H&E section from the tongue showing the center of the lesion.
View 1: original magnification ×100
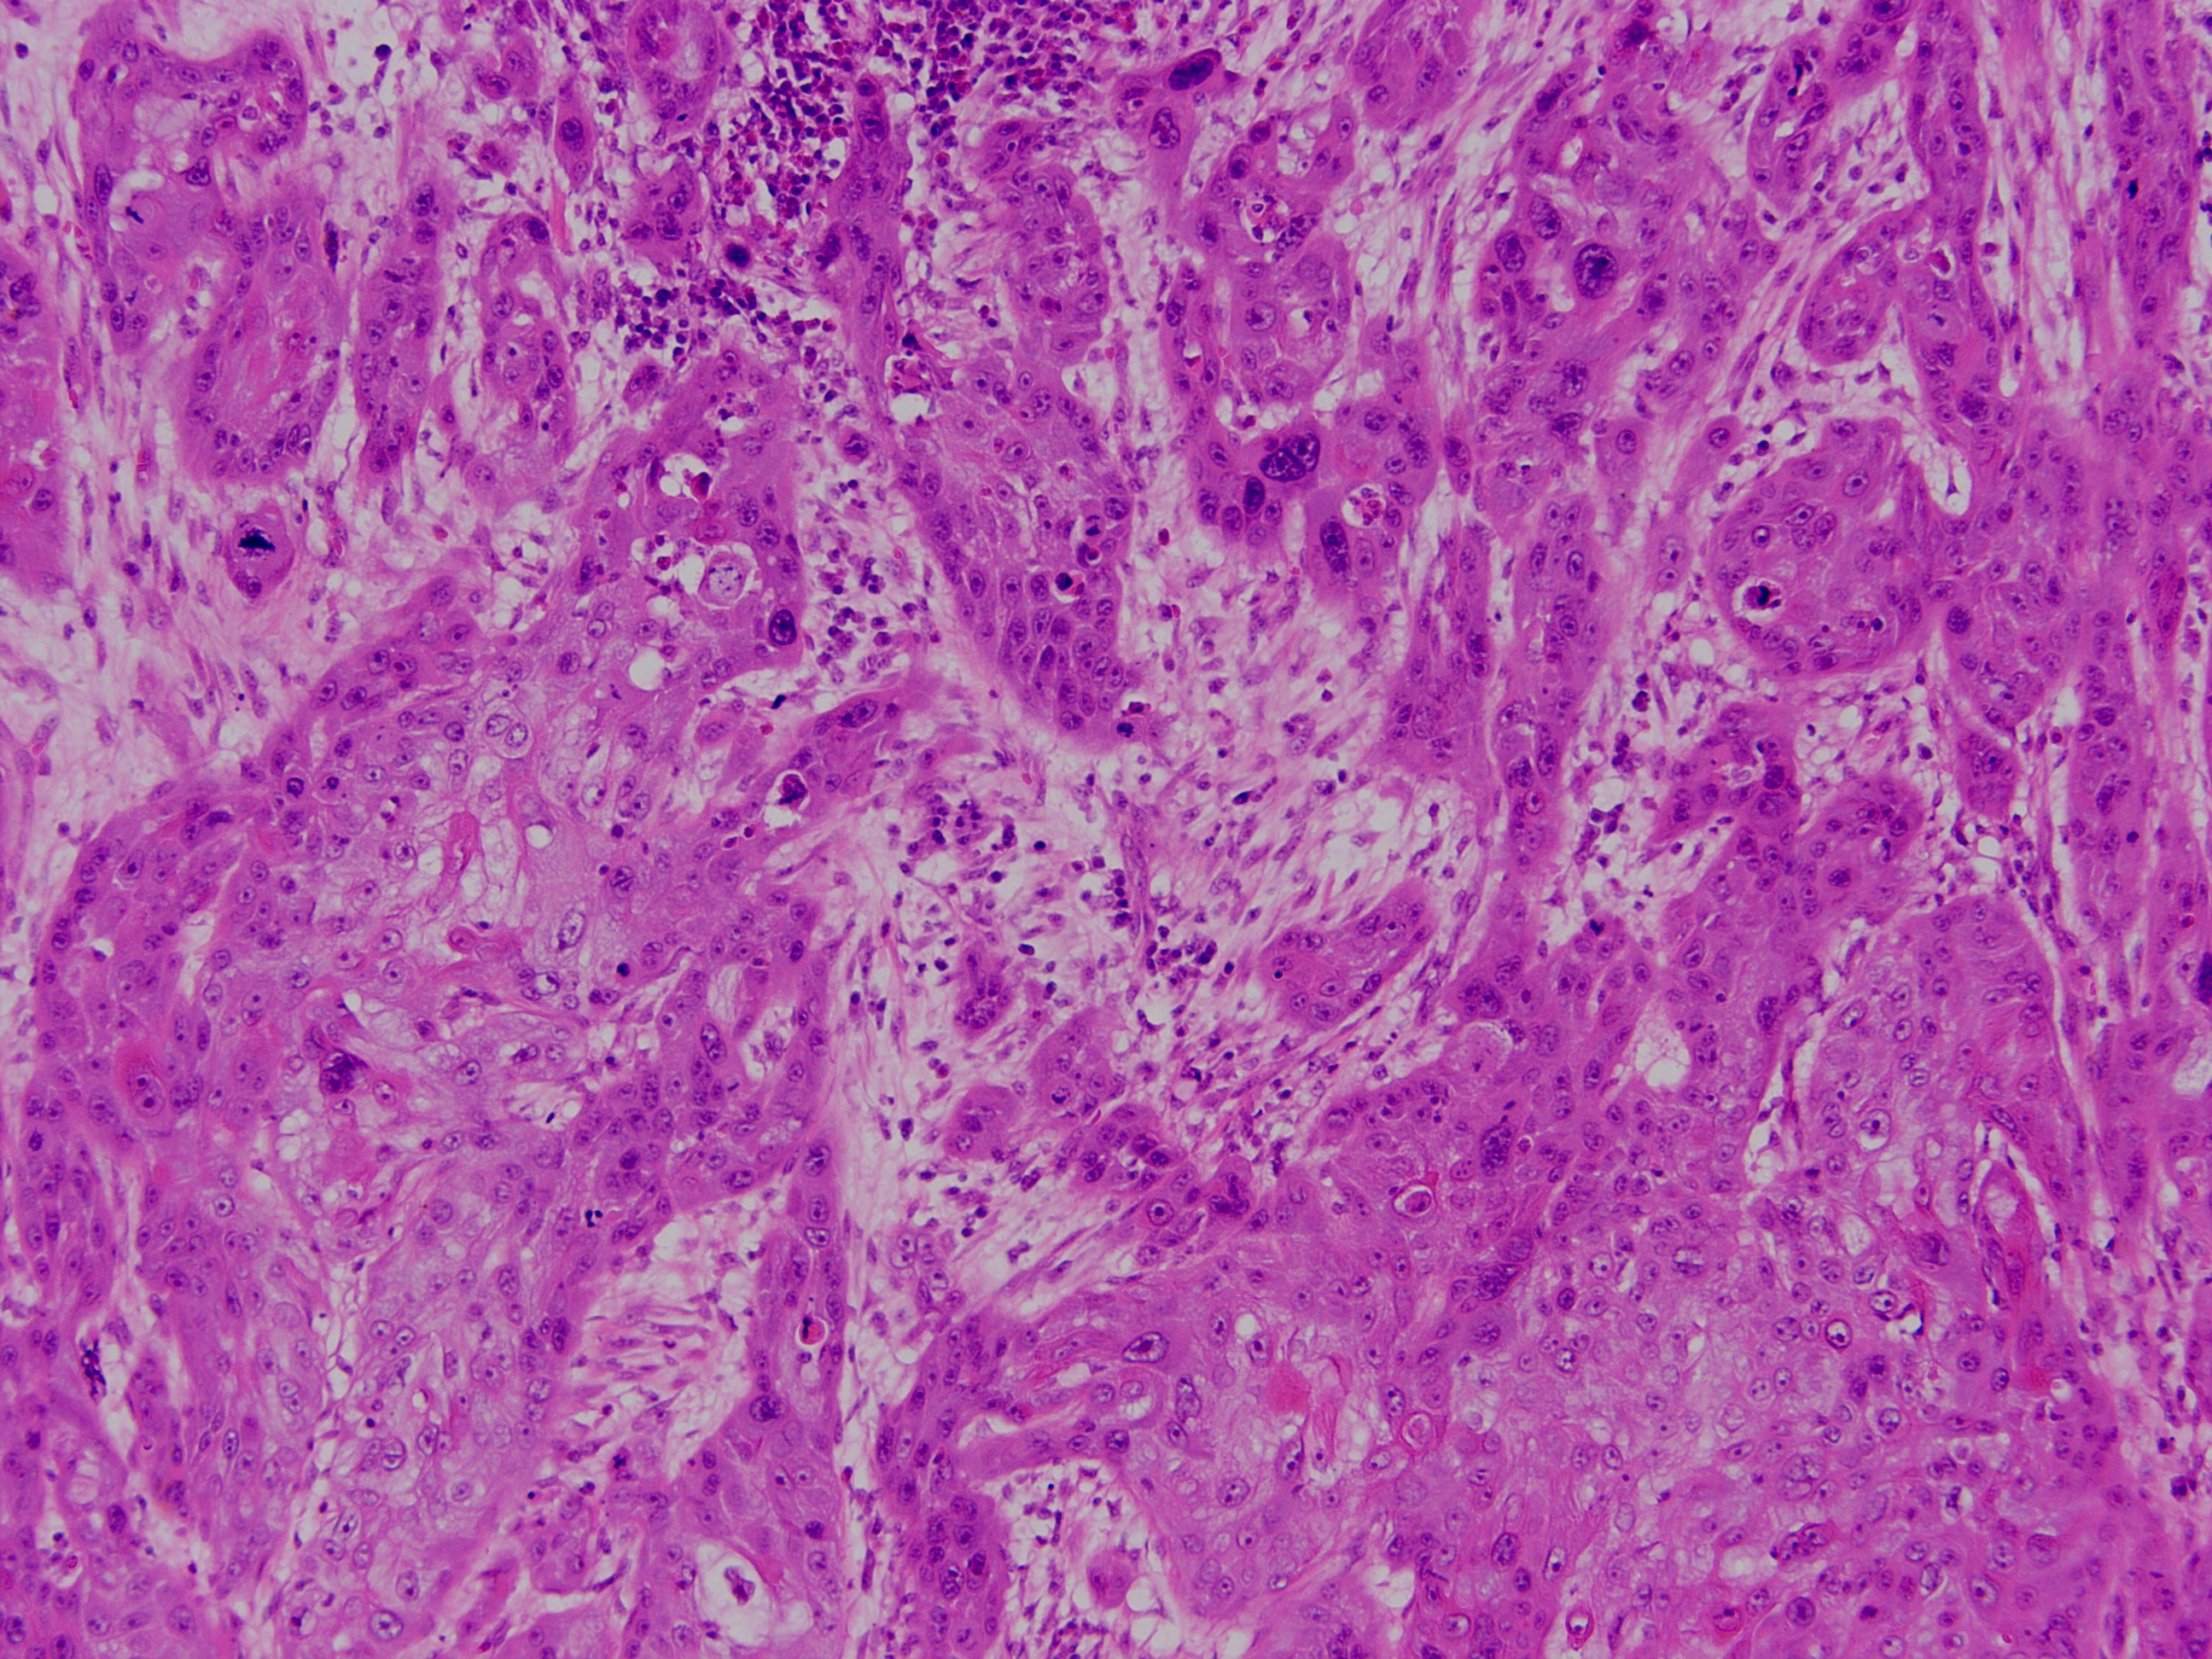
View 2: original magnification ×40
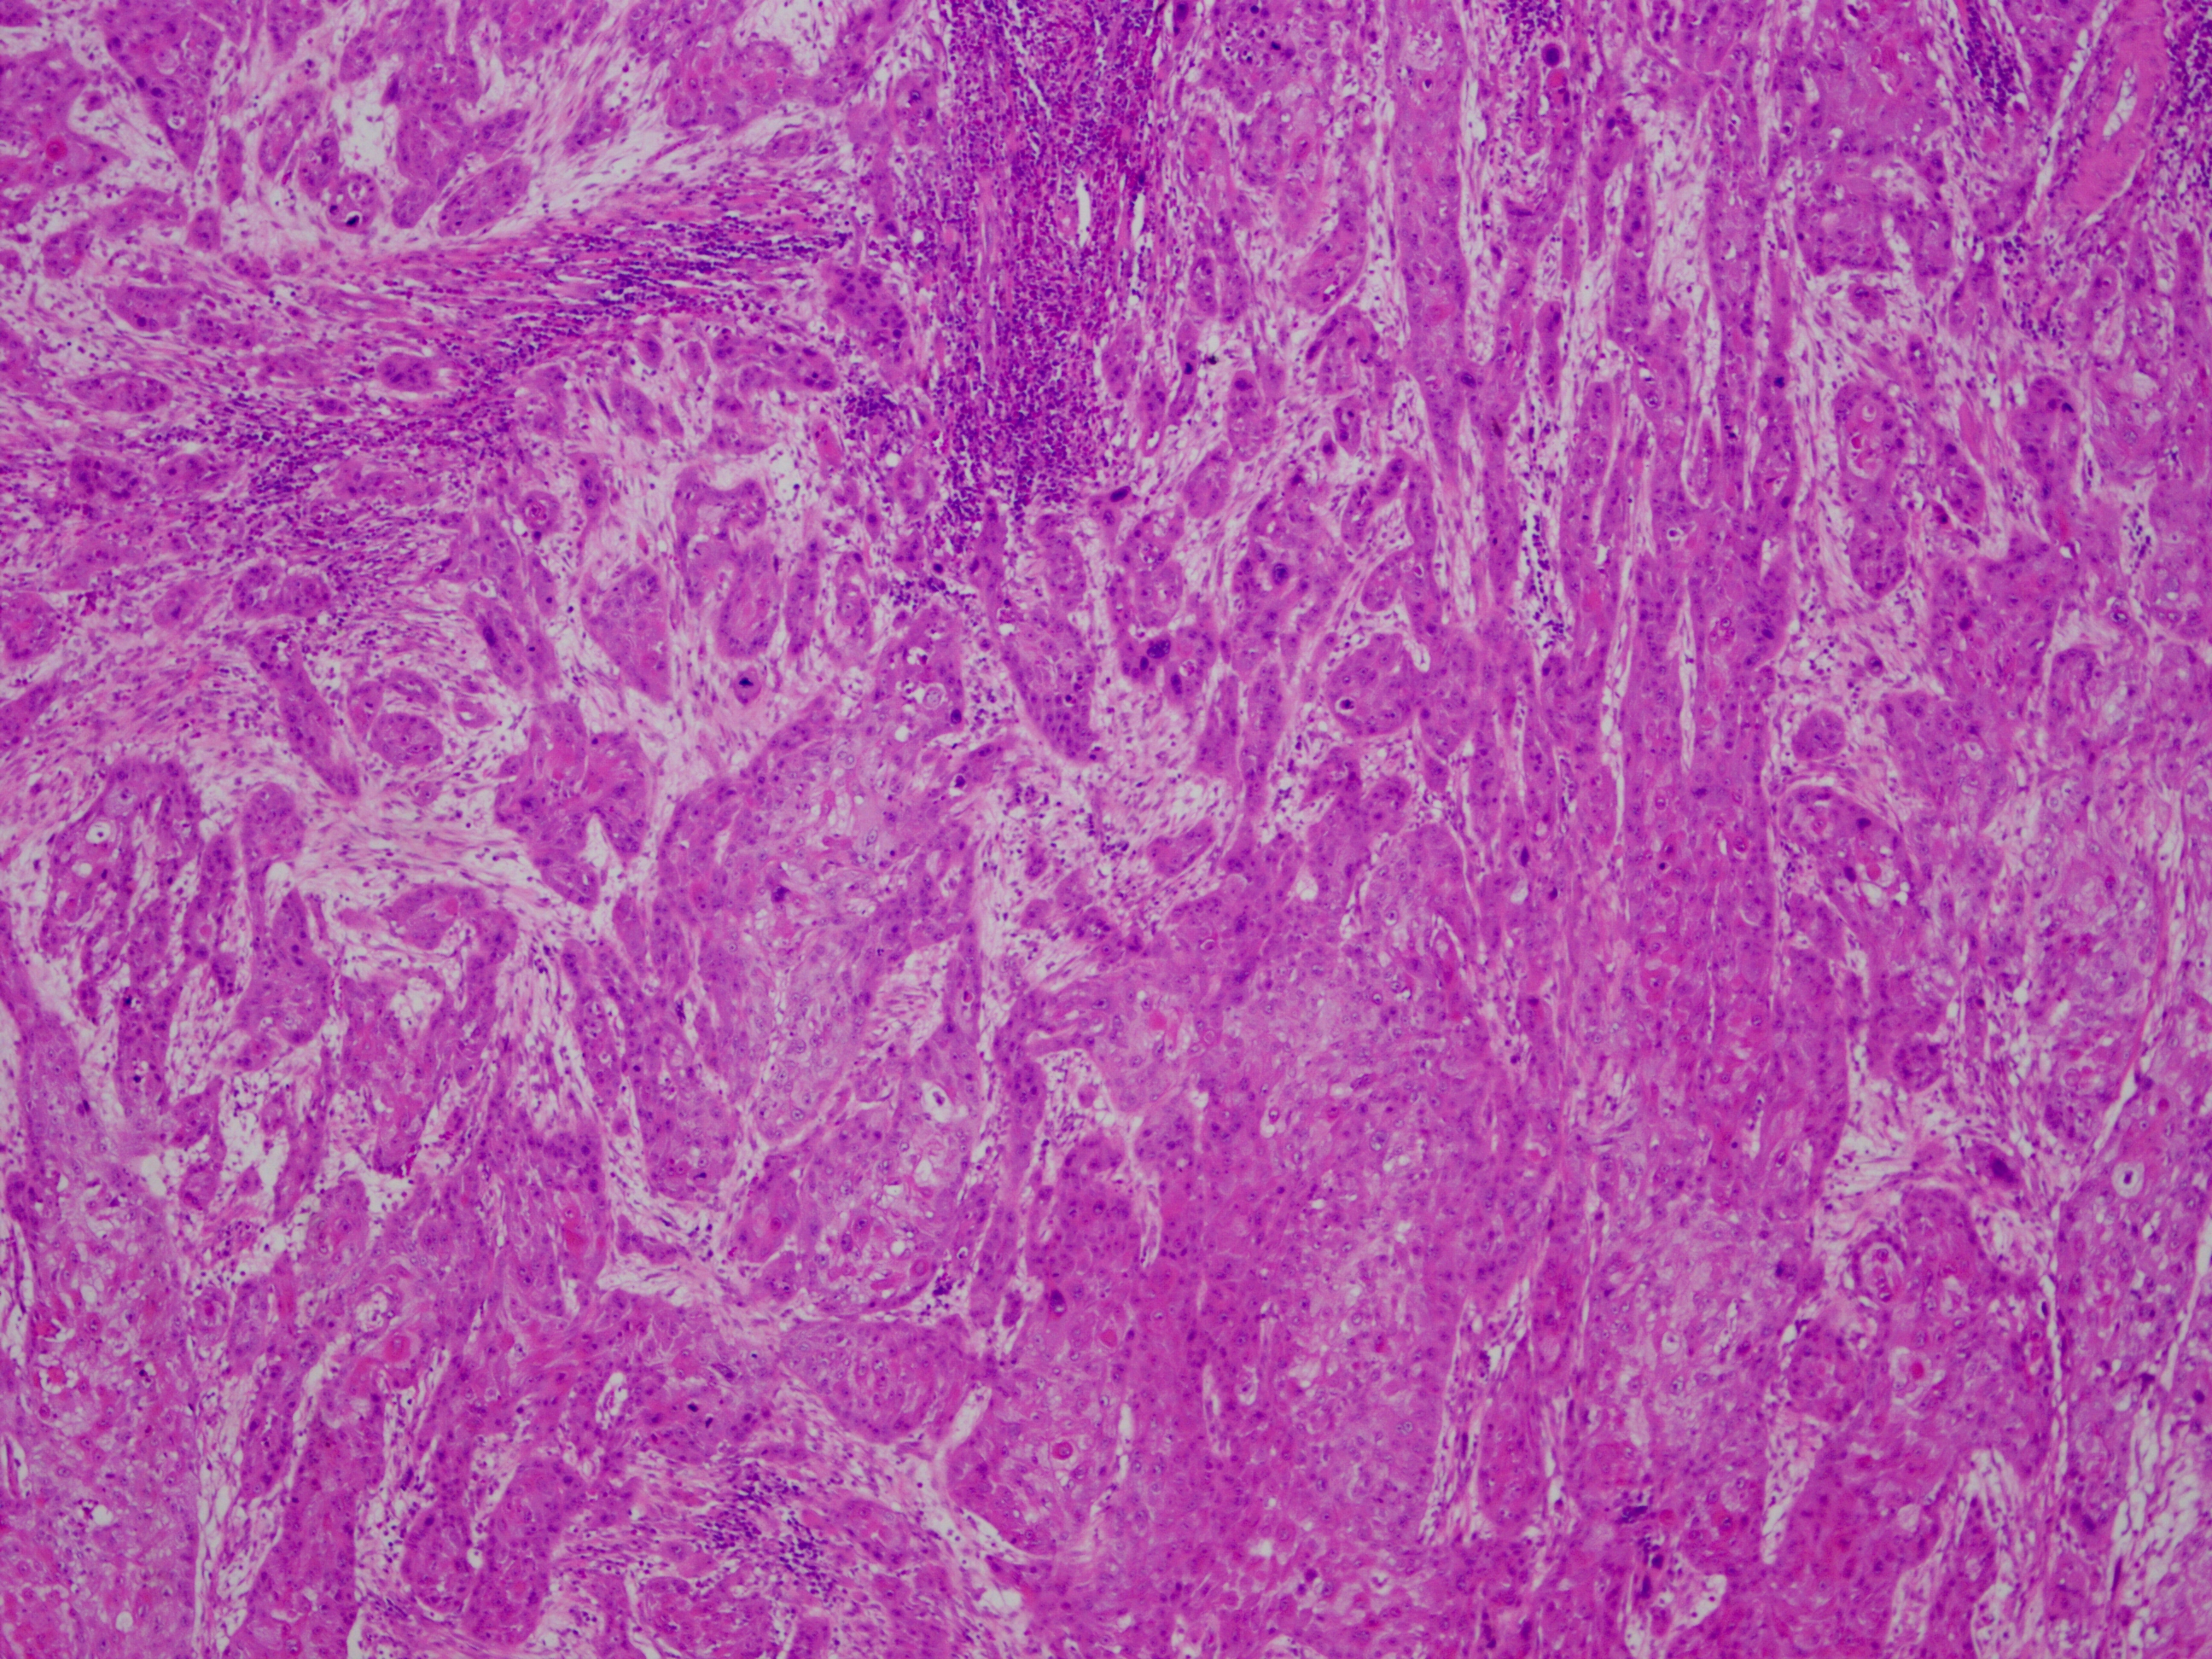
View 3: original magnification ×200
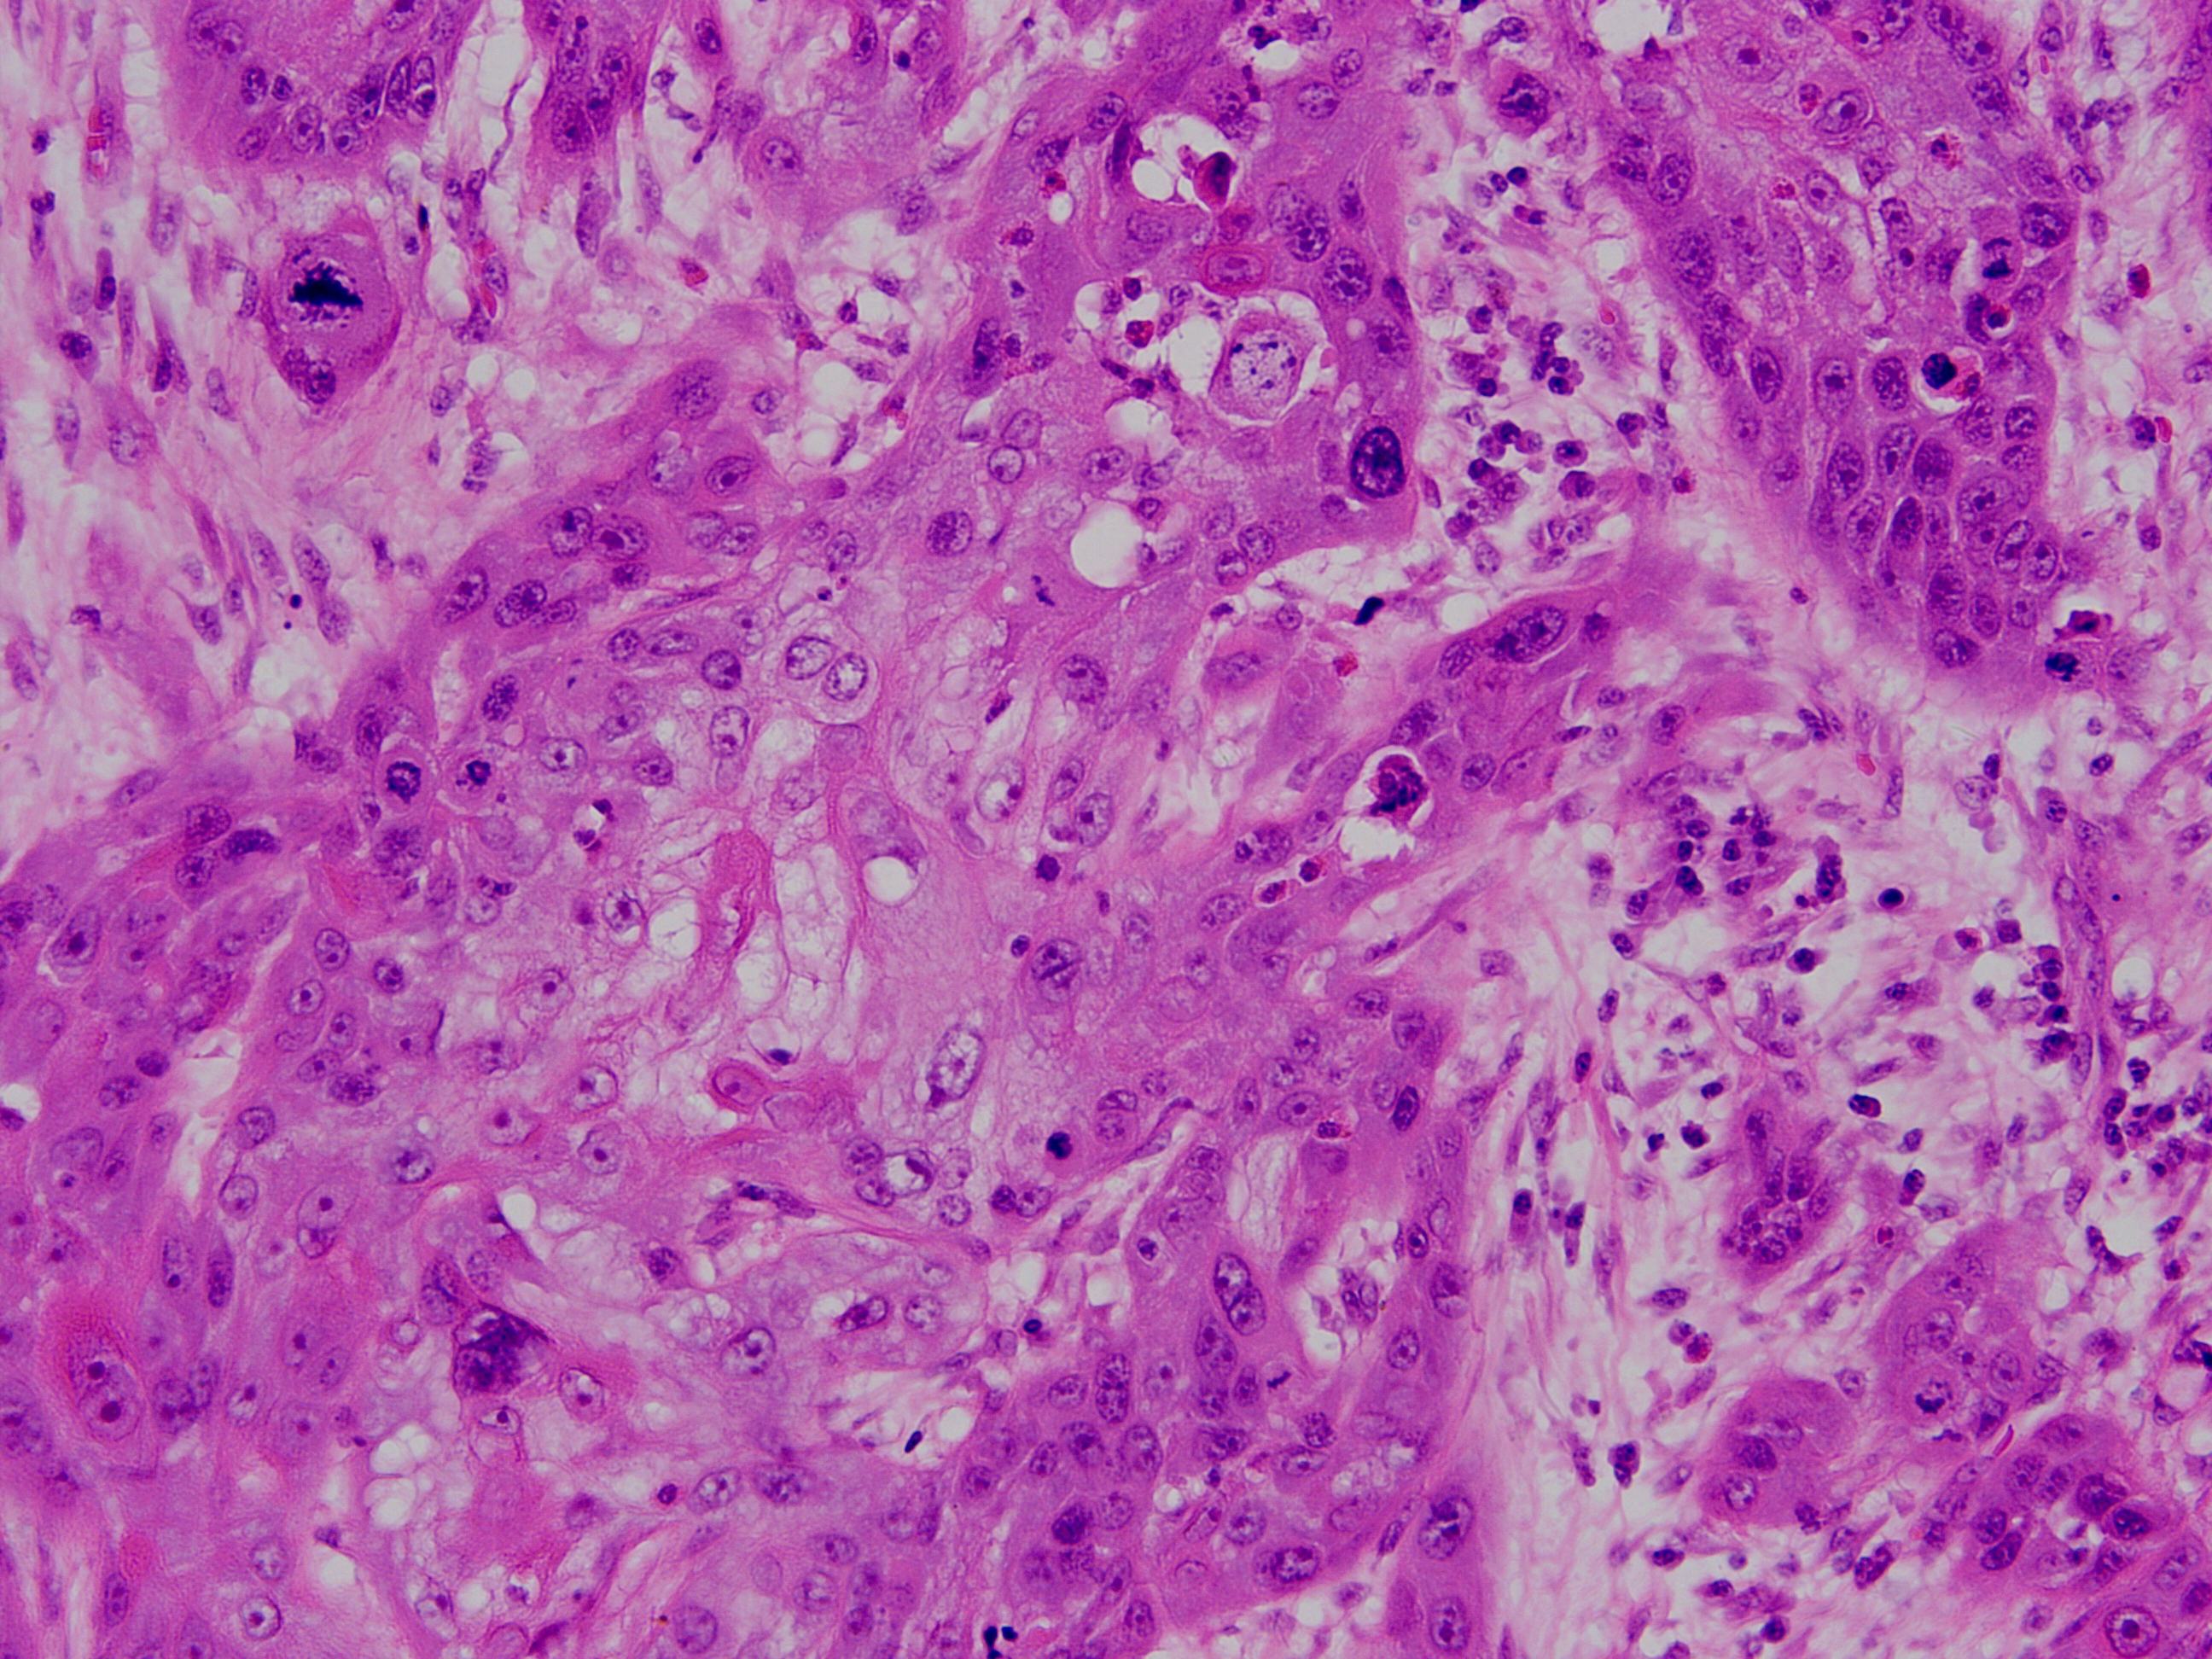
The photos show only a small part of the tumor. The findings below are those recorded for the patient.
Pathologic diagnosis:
Squamous cell carcinoma, moderately differentiated.
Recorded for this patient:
The record shows no intravascular tumor emboli, perineural invasion or lymph node metastasis. The surgical margin was recorded as clear of tumor.